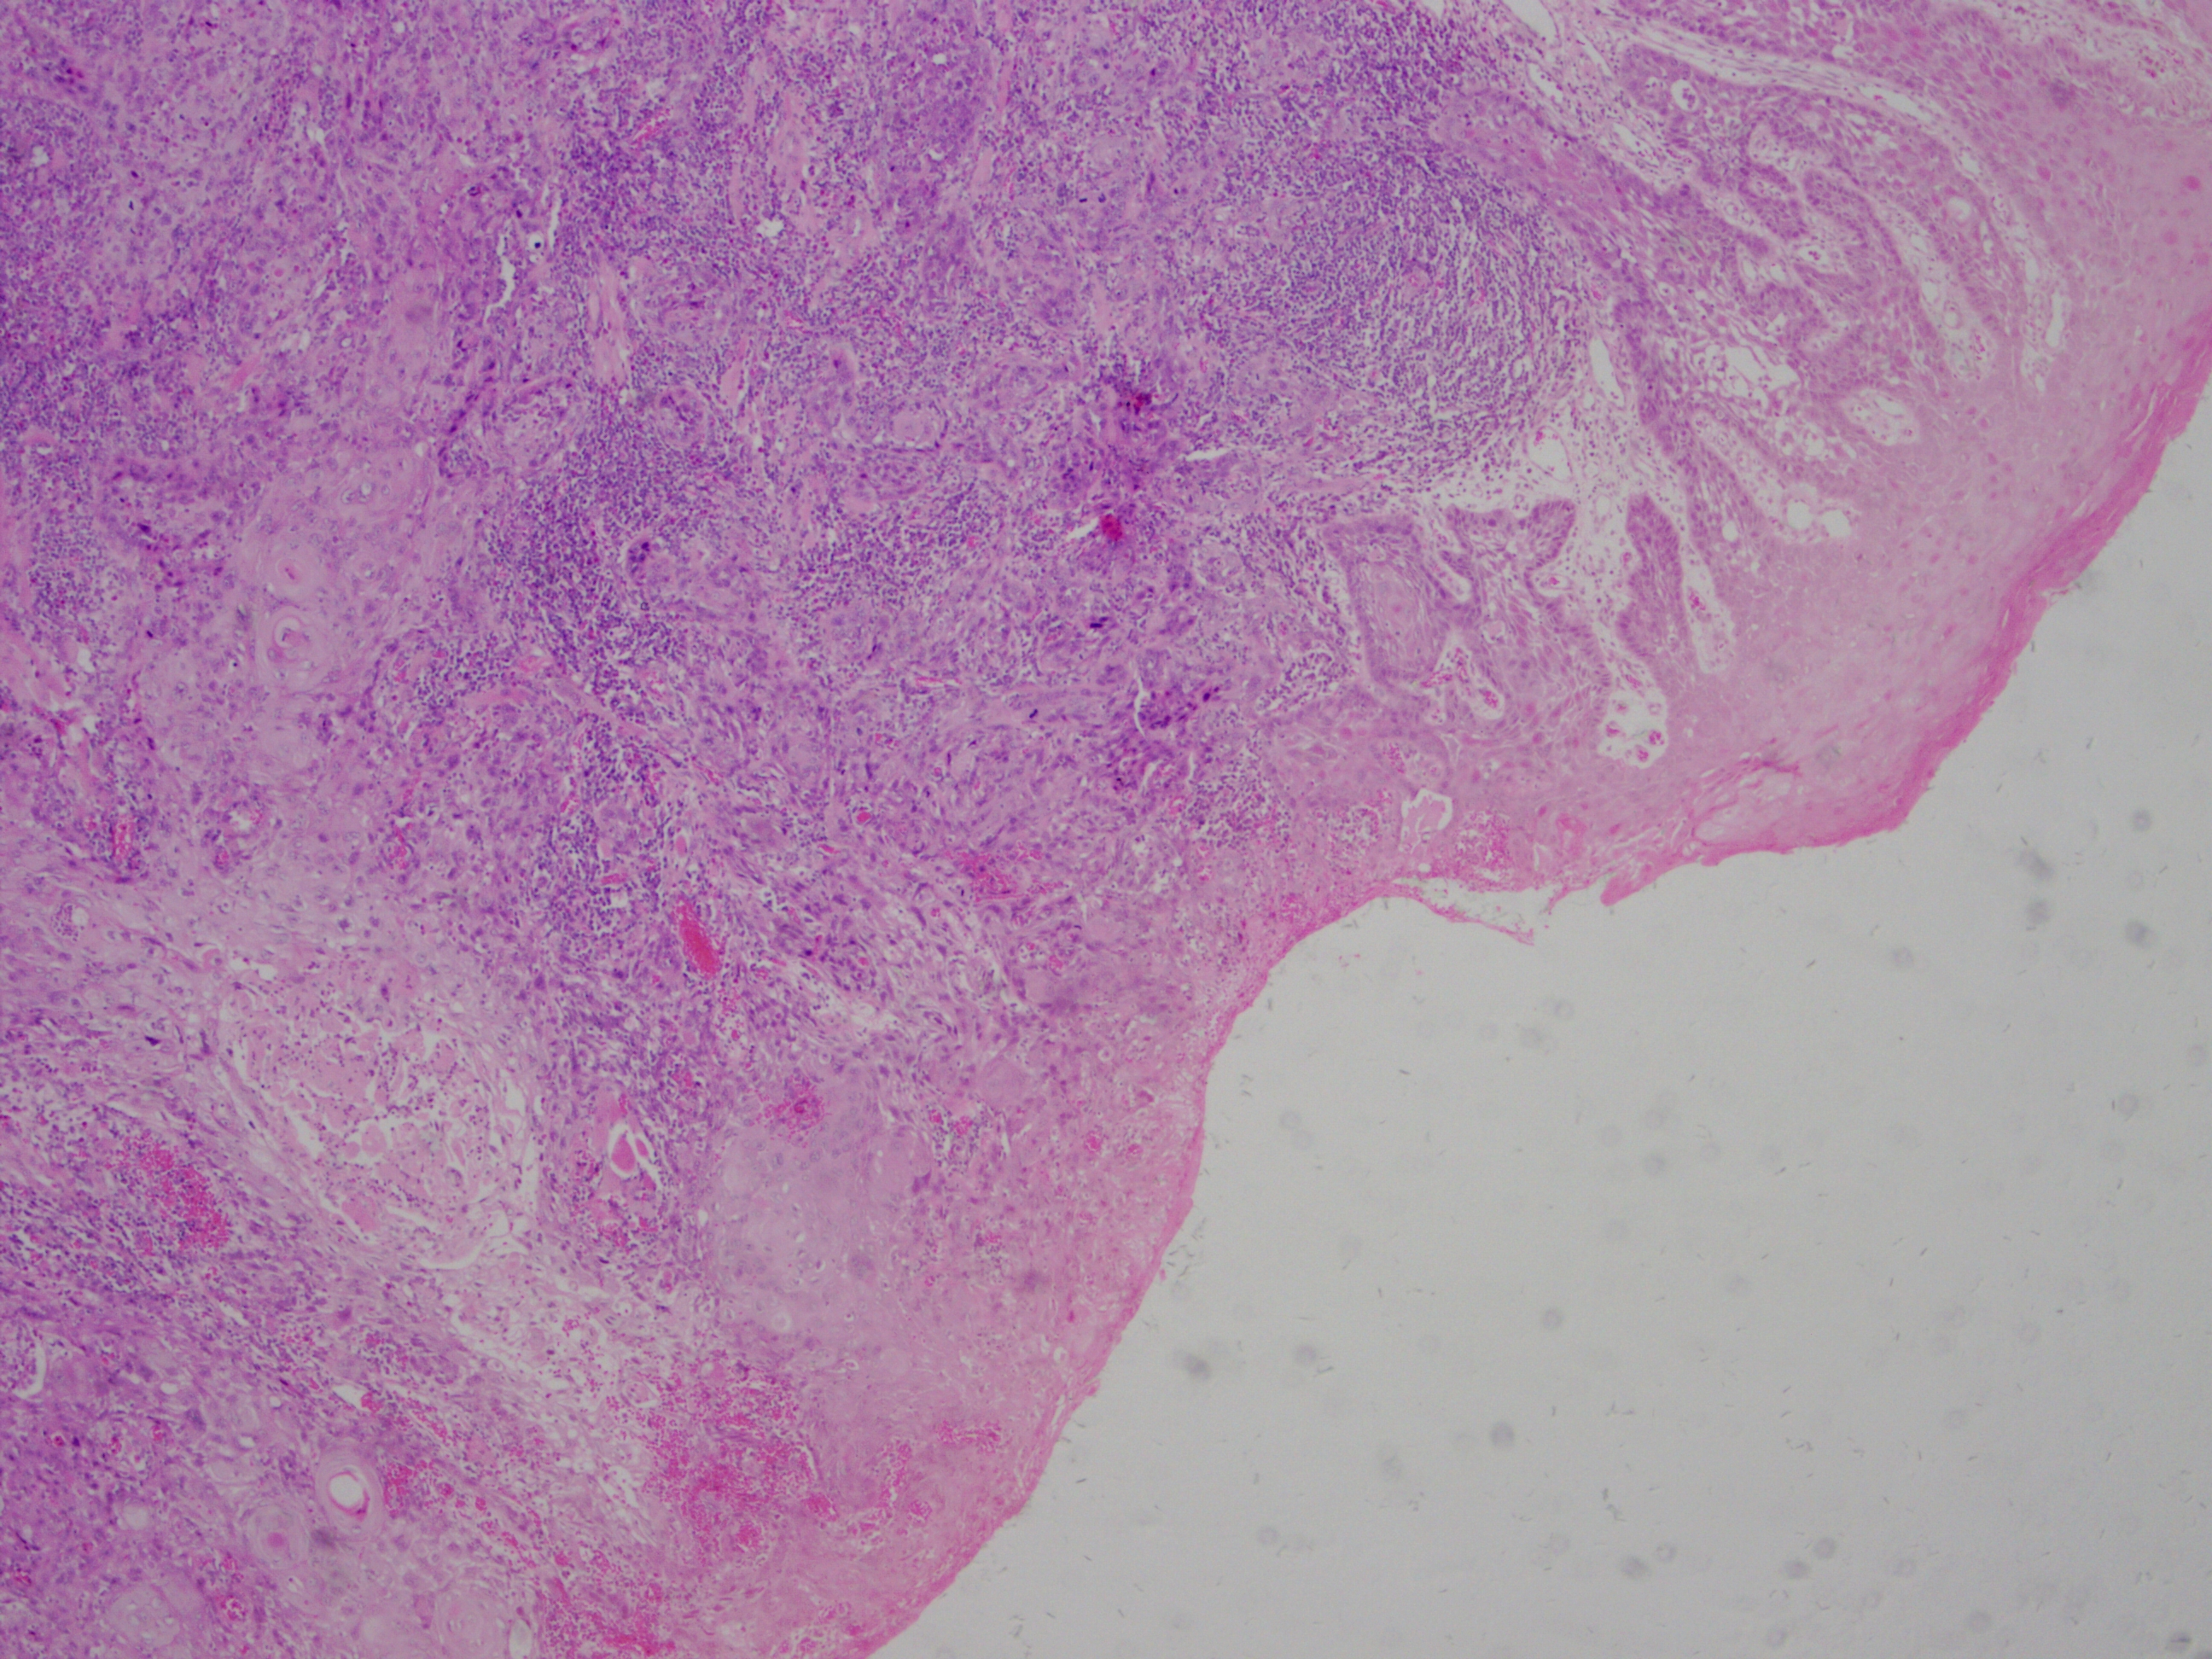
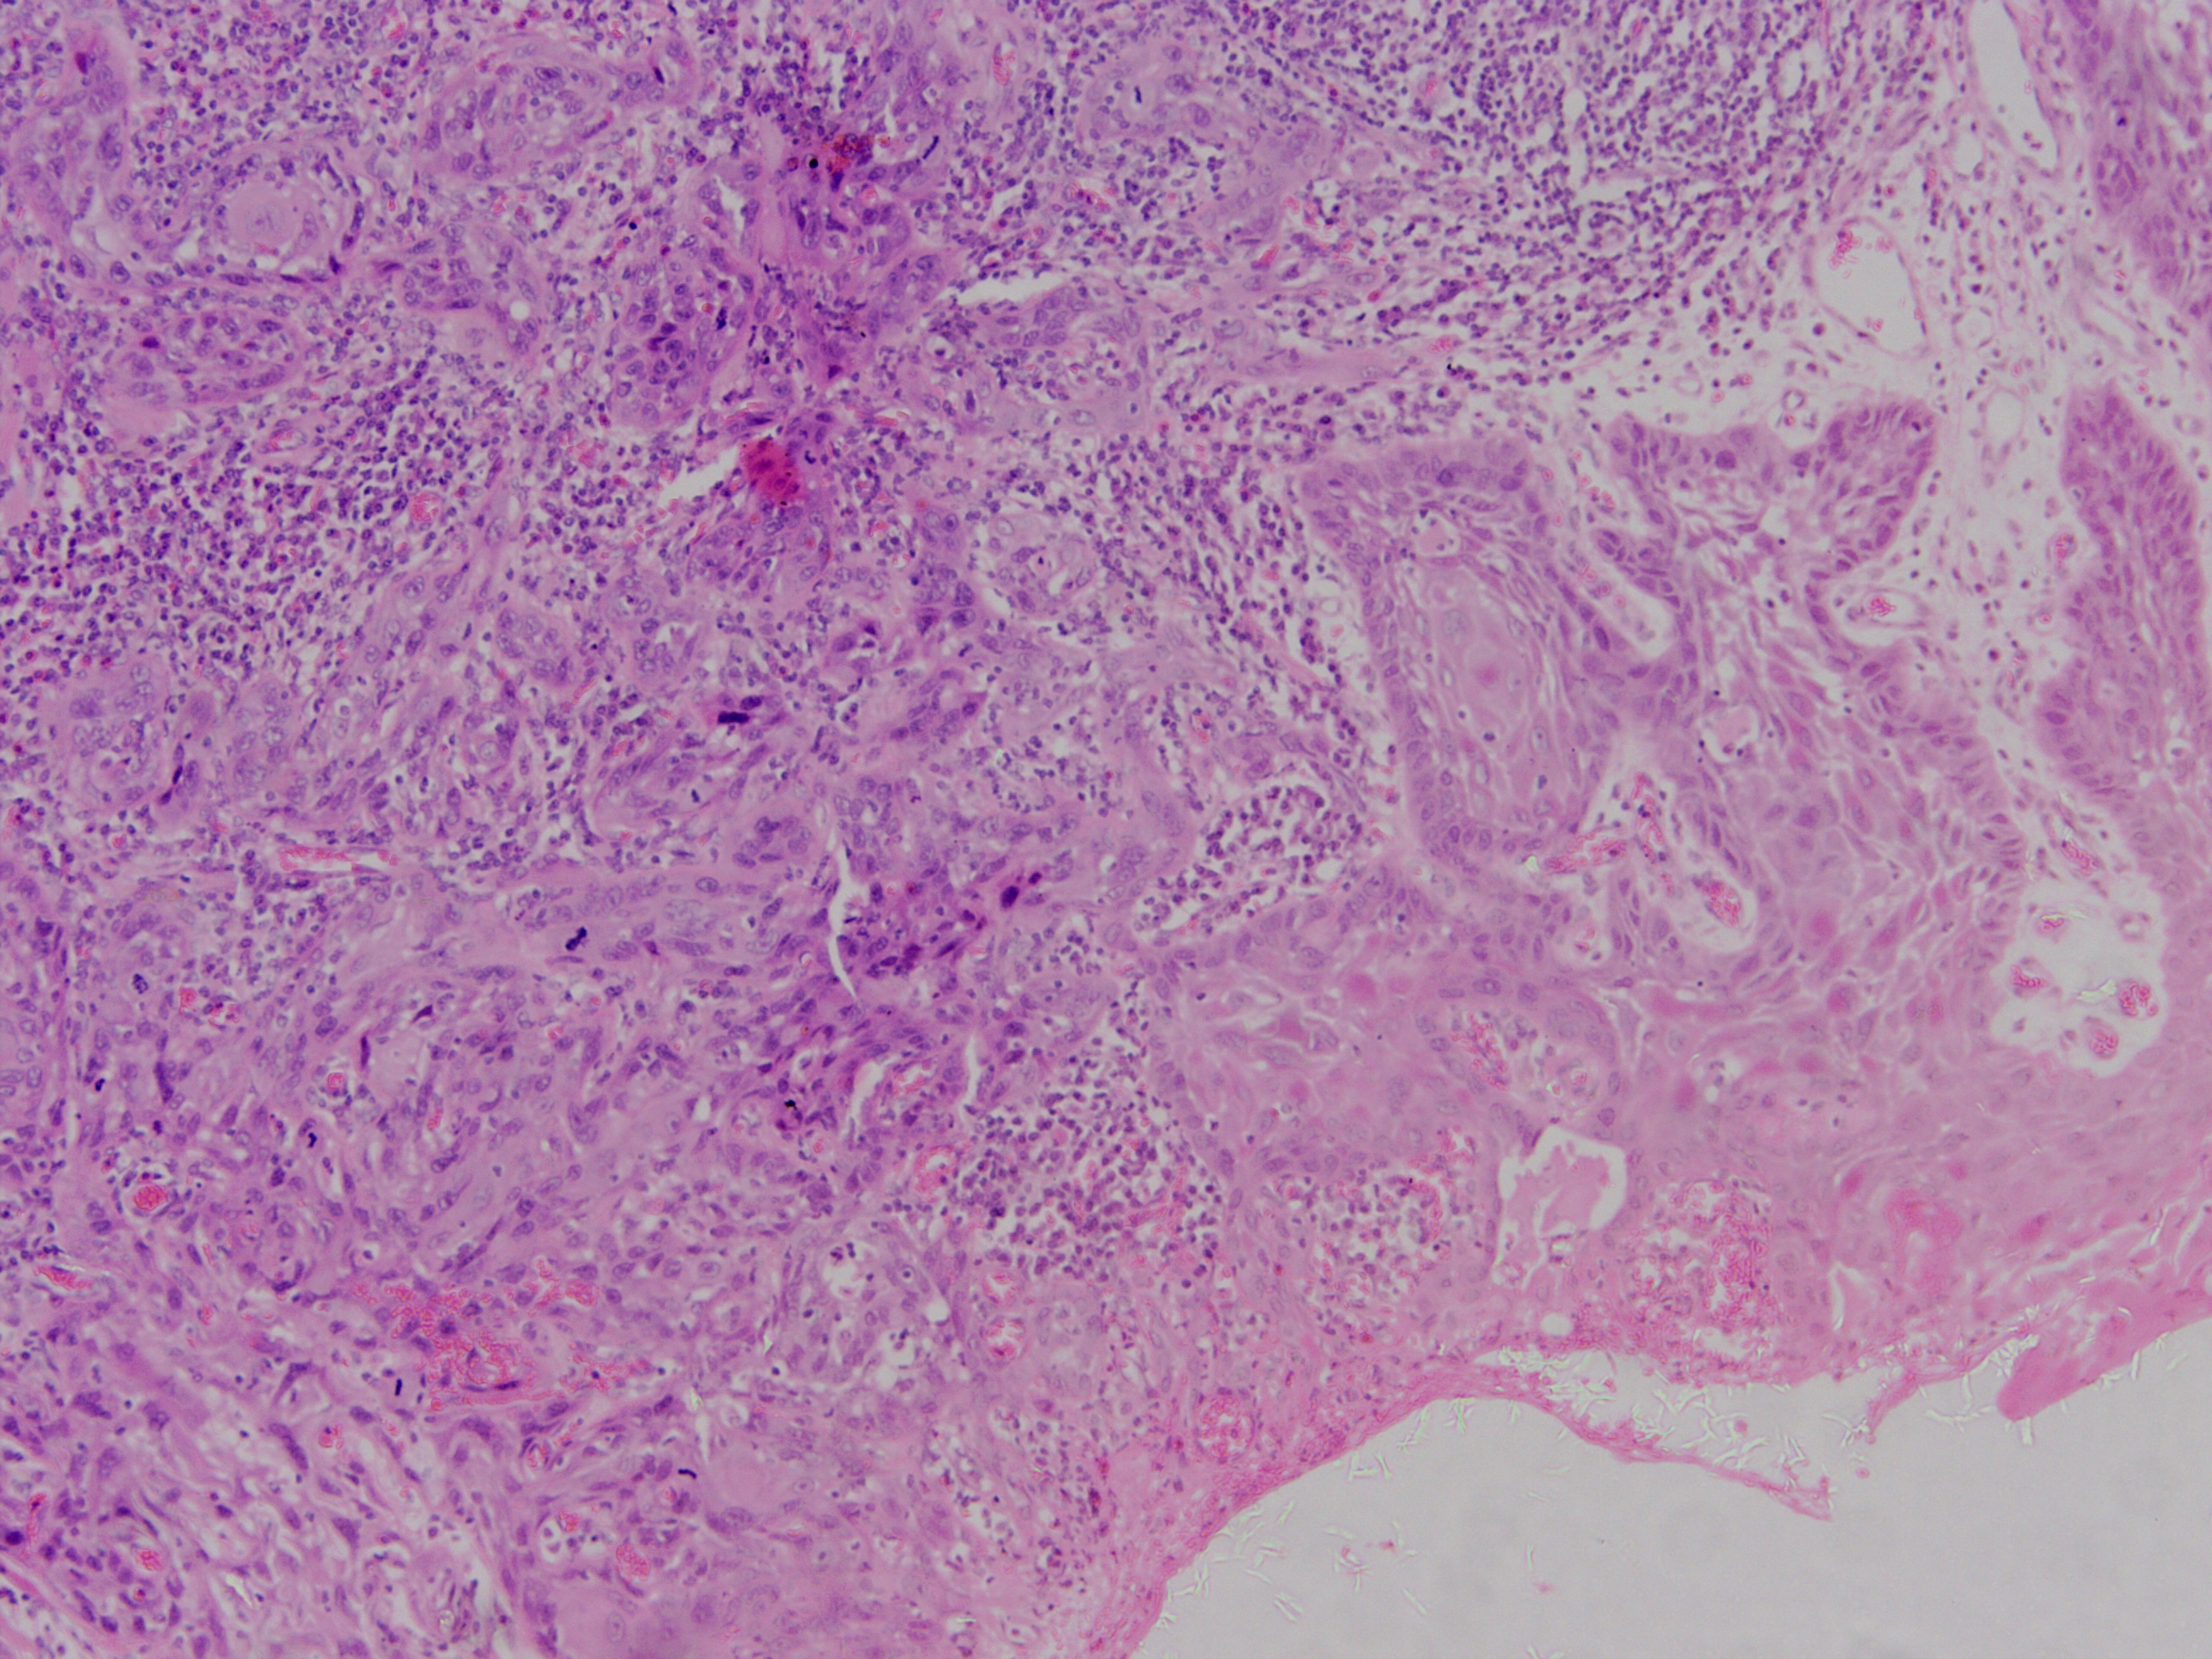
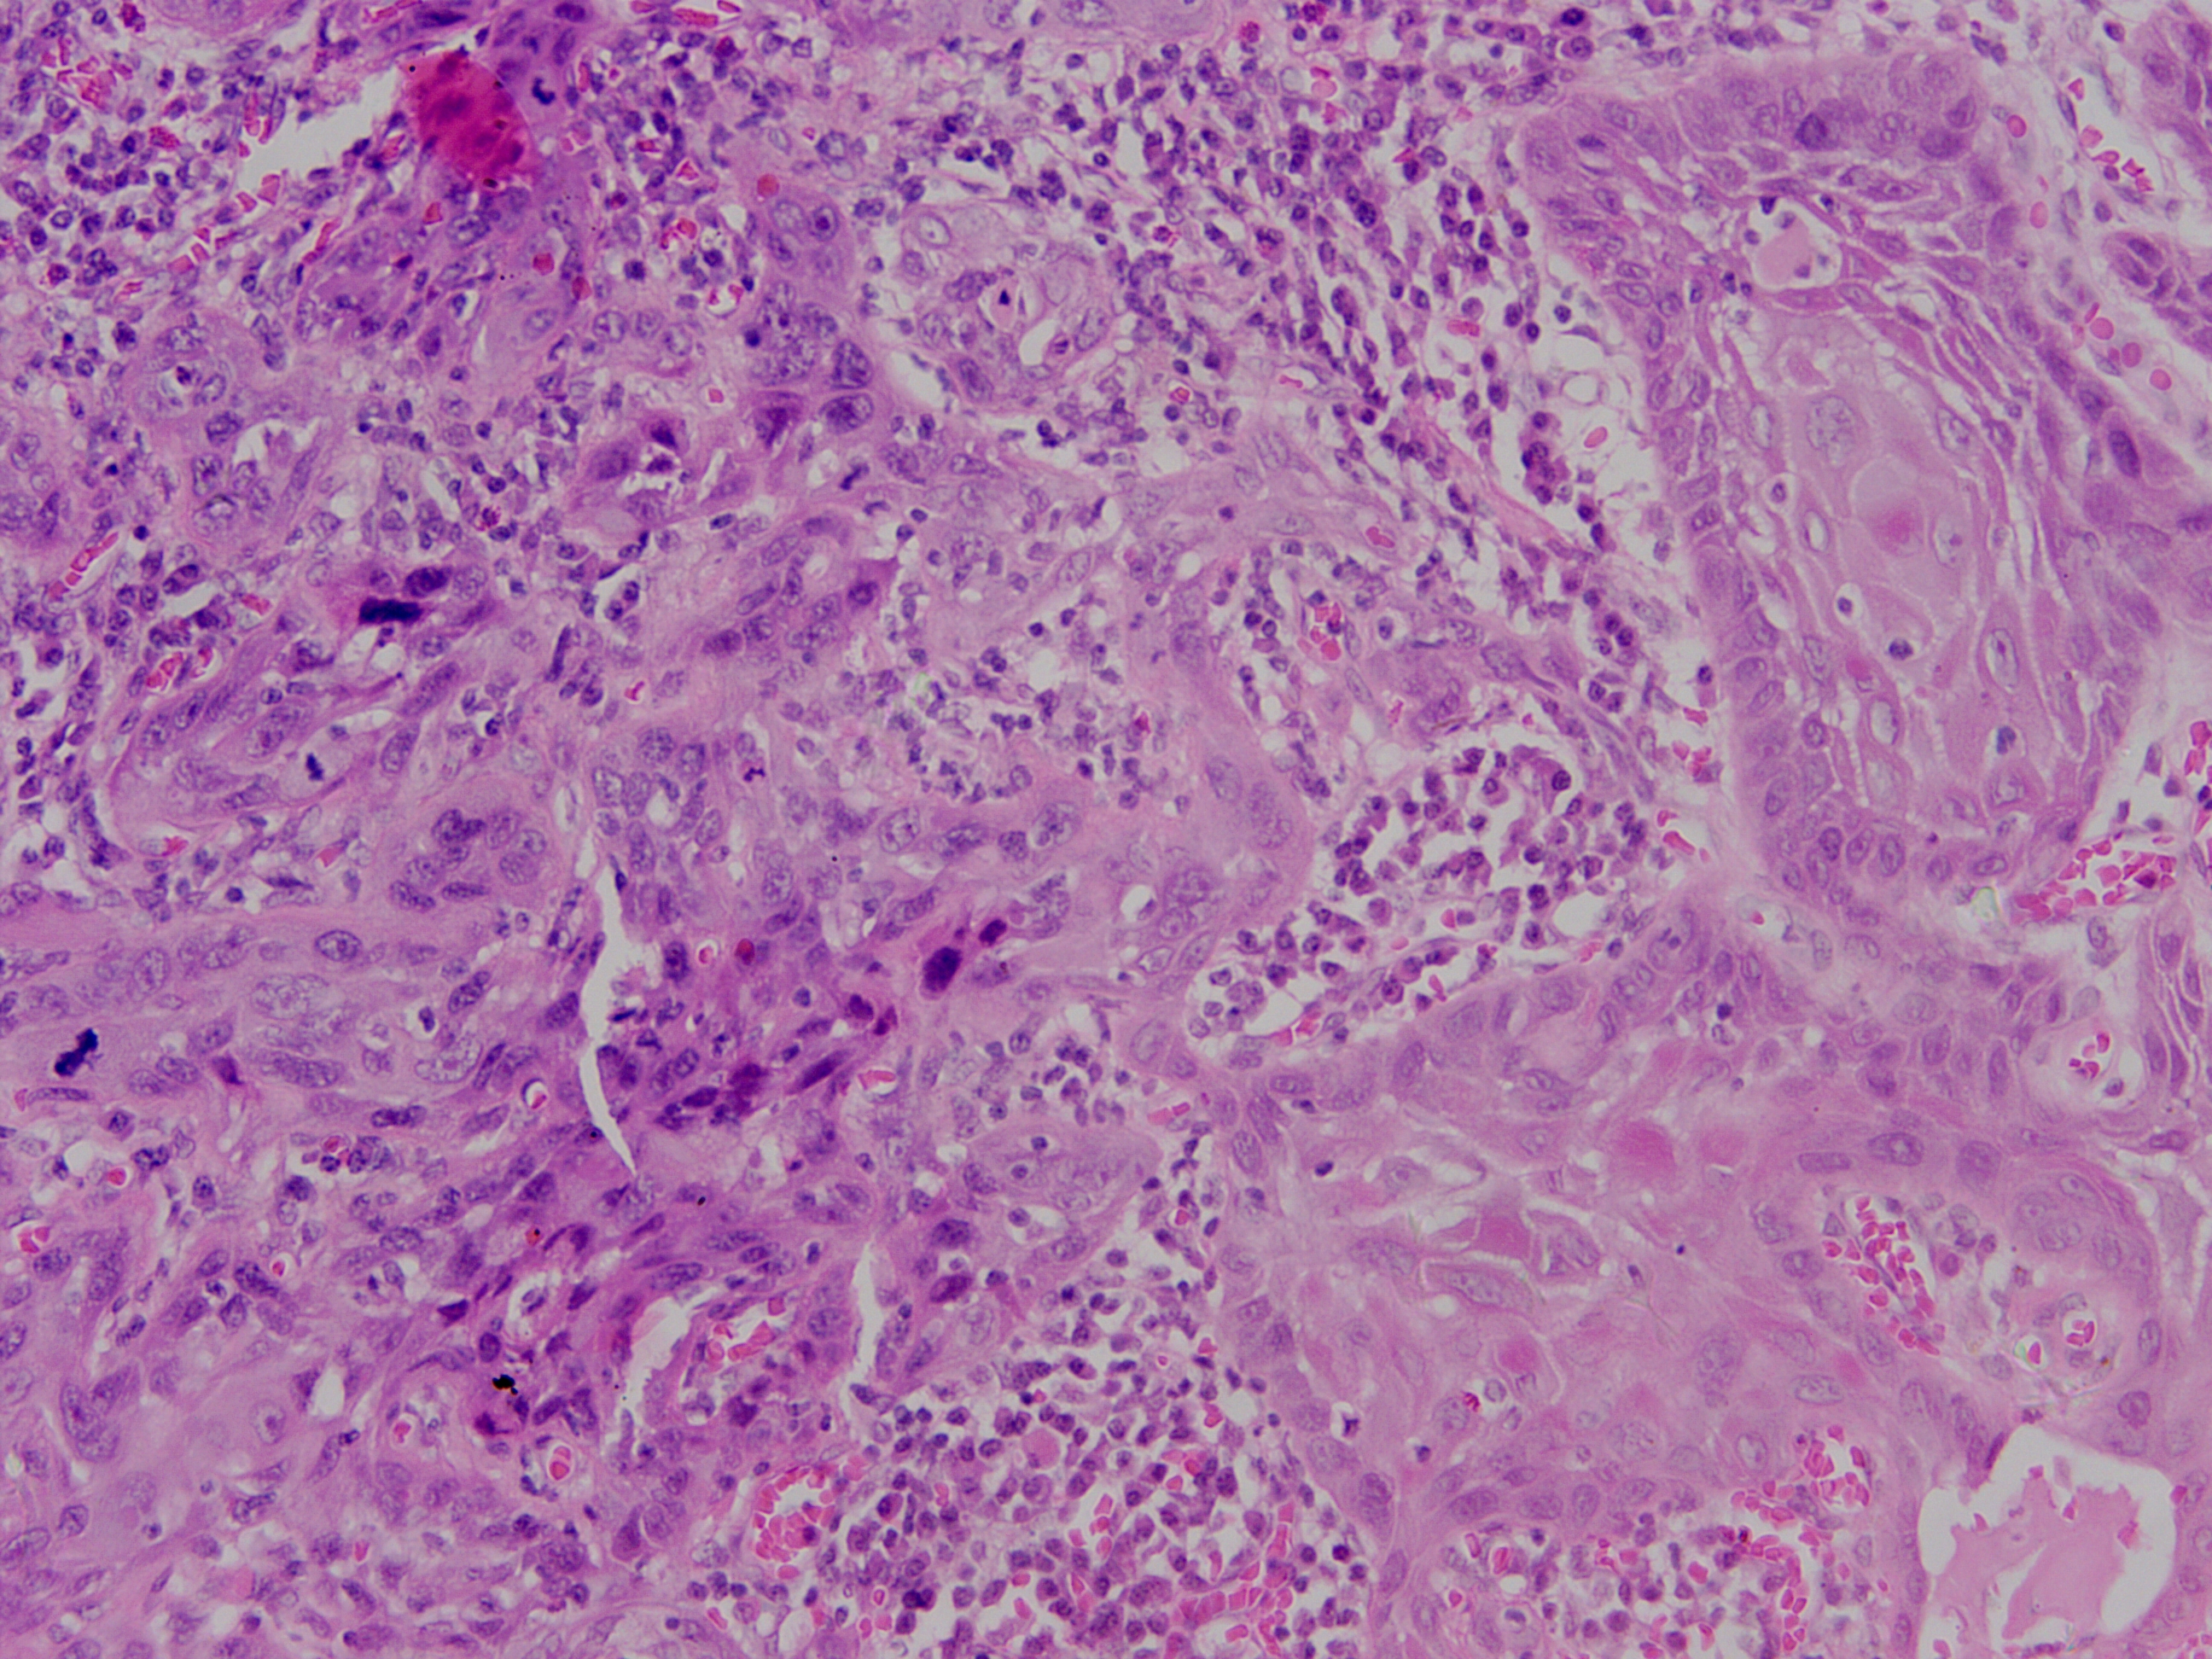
Light microscopy, hematoxylin and eosin stain, tissue from the tongue. In view is the lesion using 4x, 10x and 20x objectives, in that order.
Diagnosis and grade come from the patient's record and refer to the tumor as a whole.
The recorded diagnosis is moderately differentiated squamous cell carcinoma of the tongue.